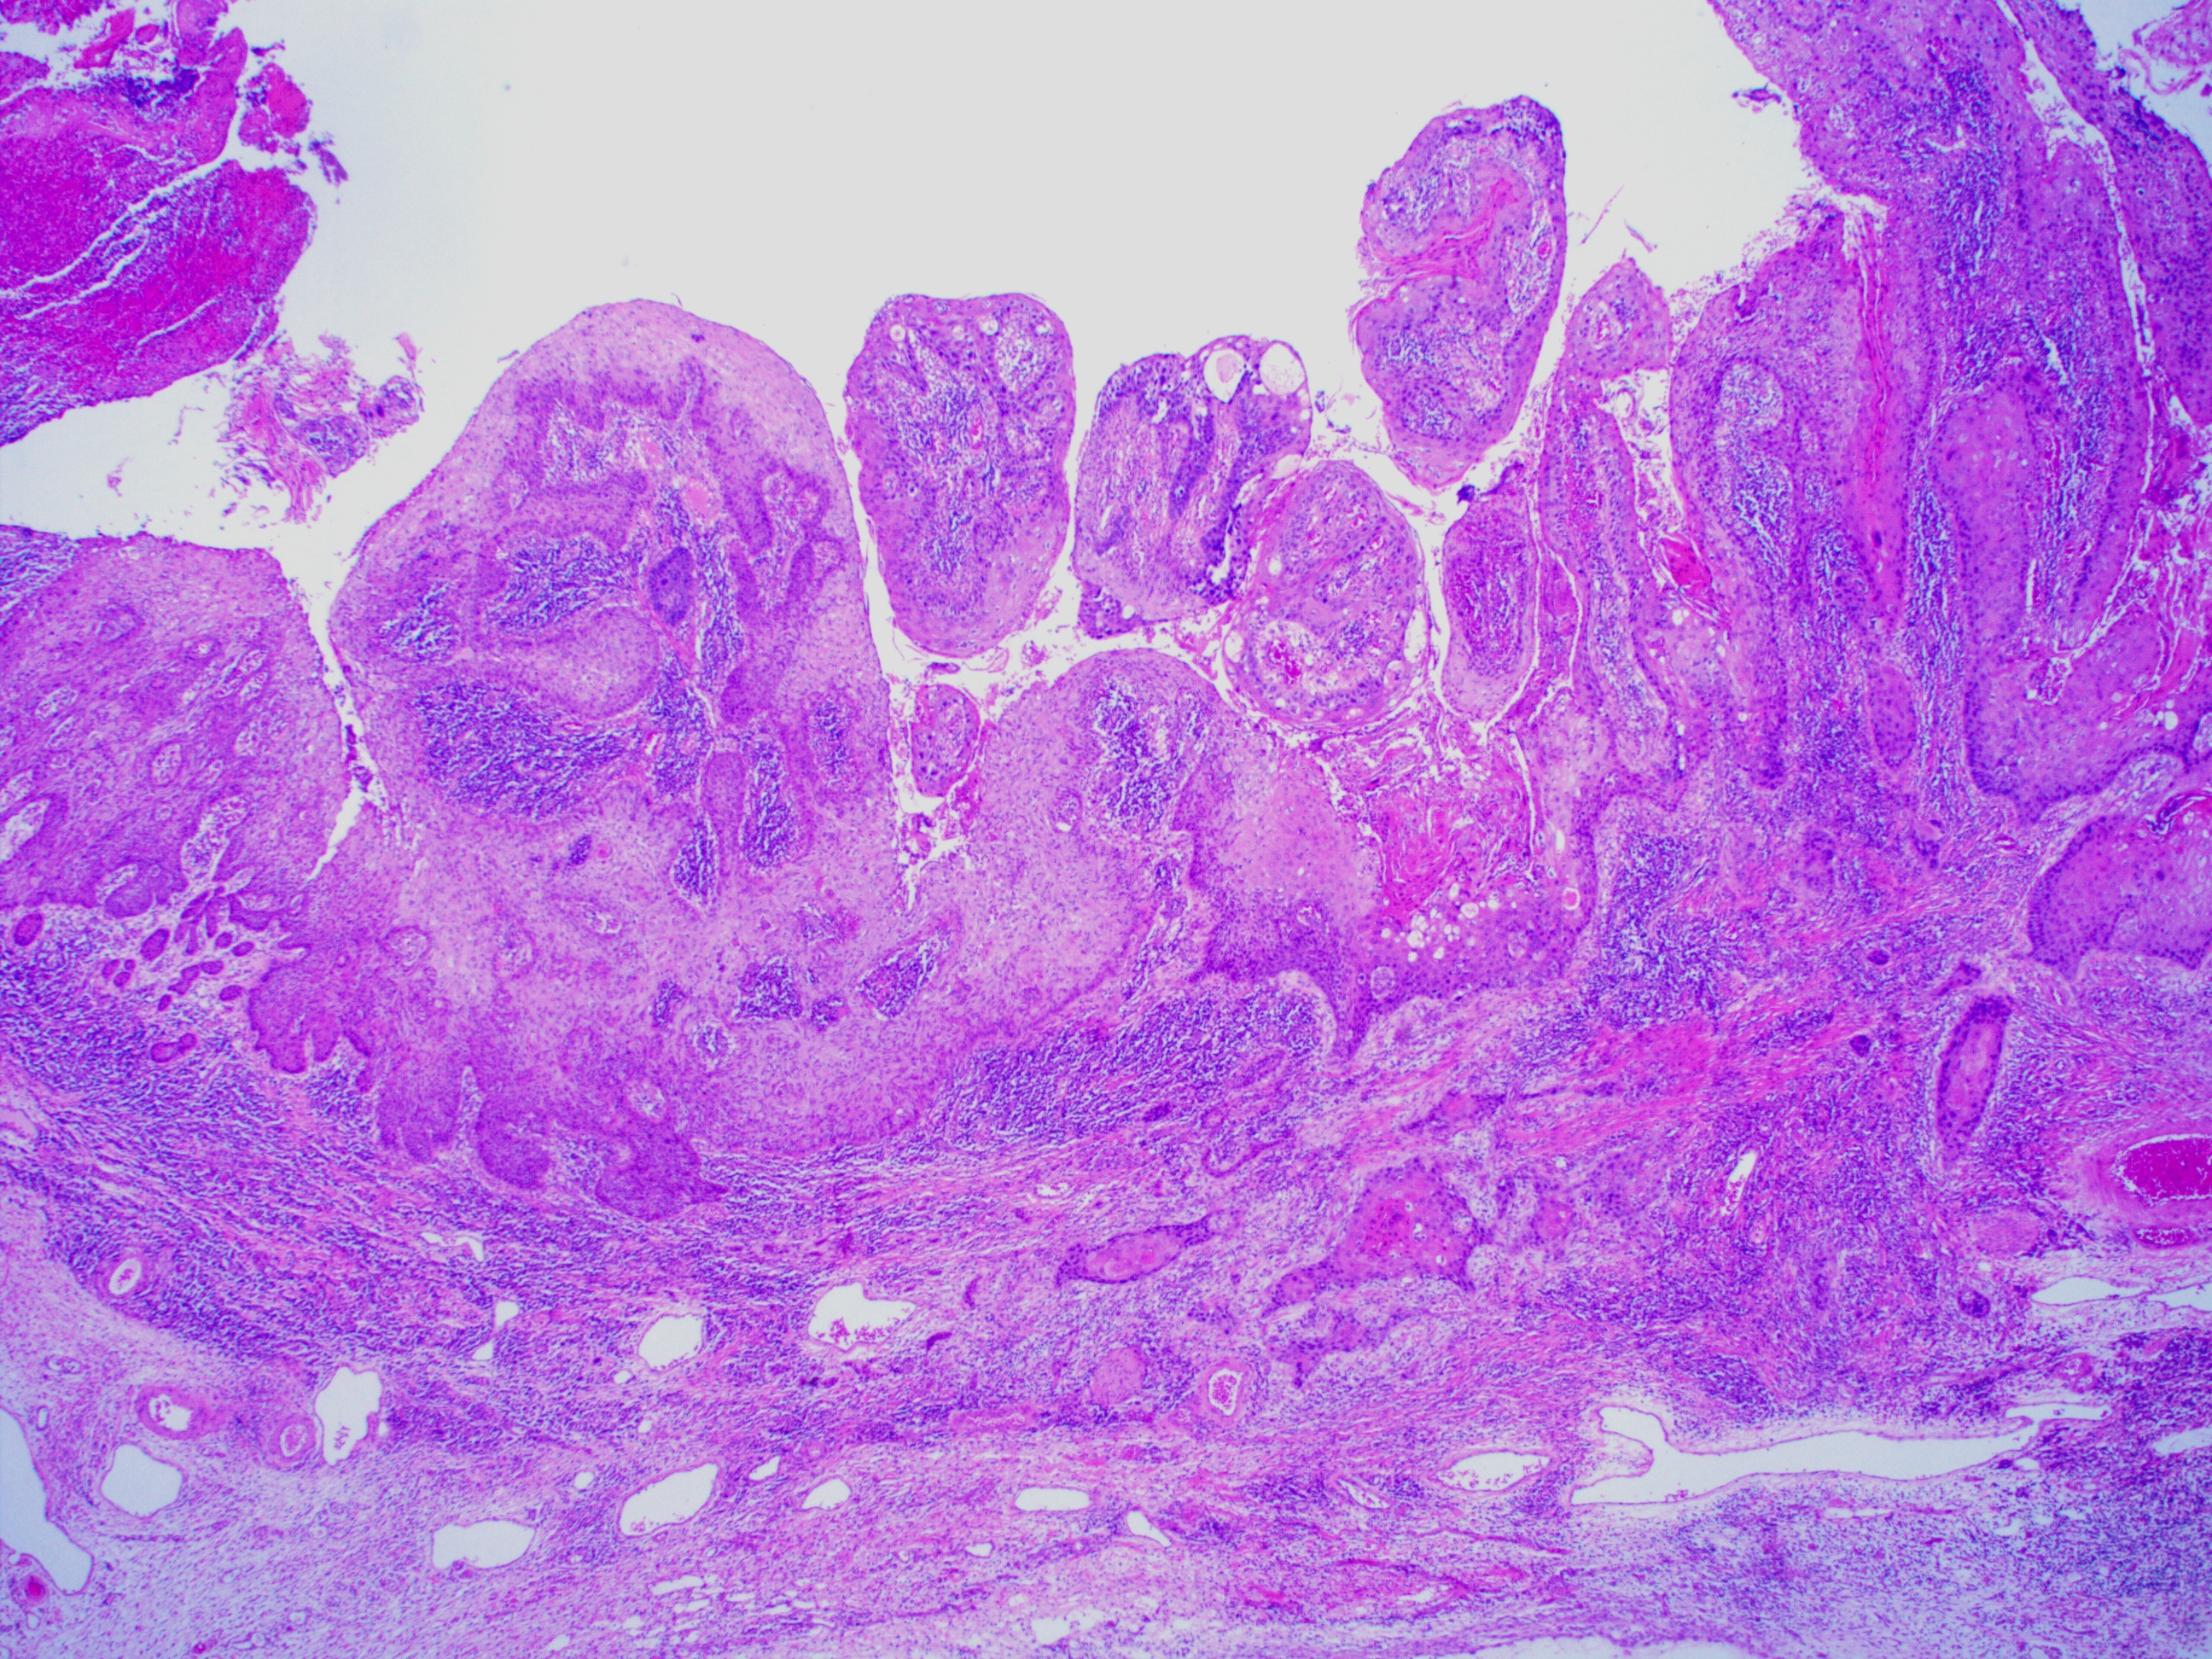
Figure 1. H&E, ×20.
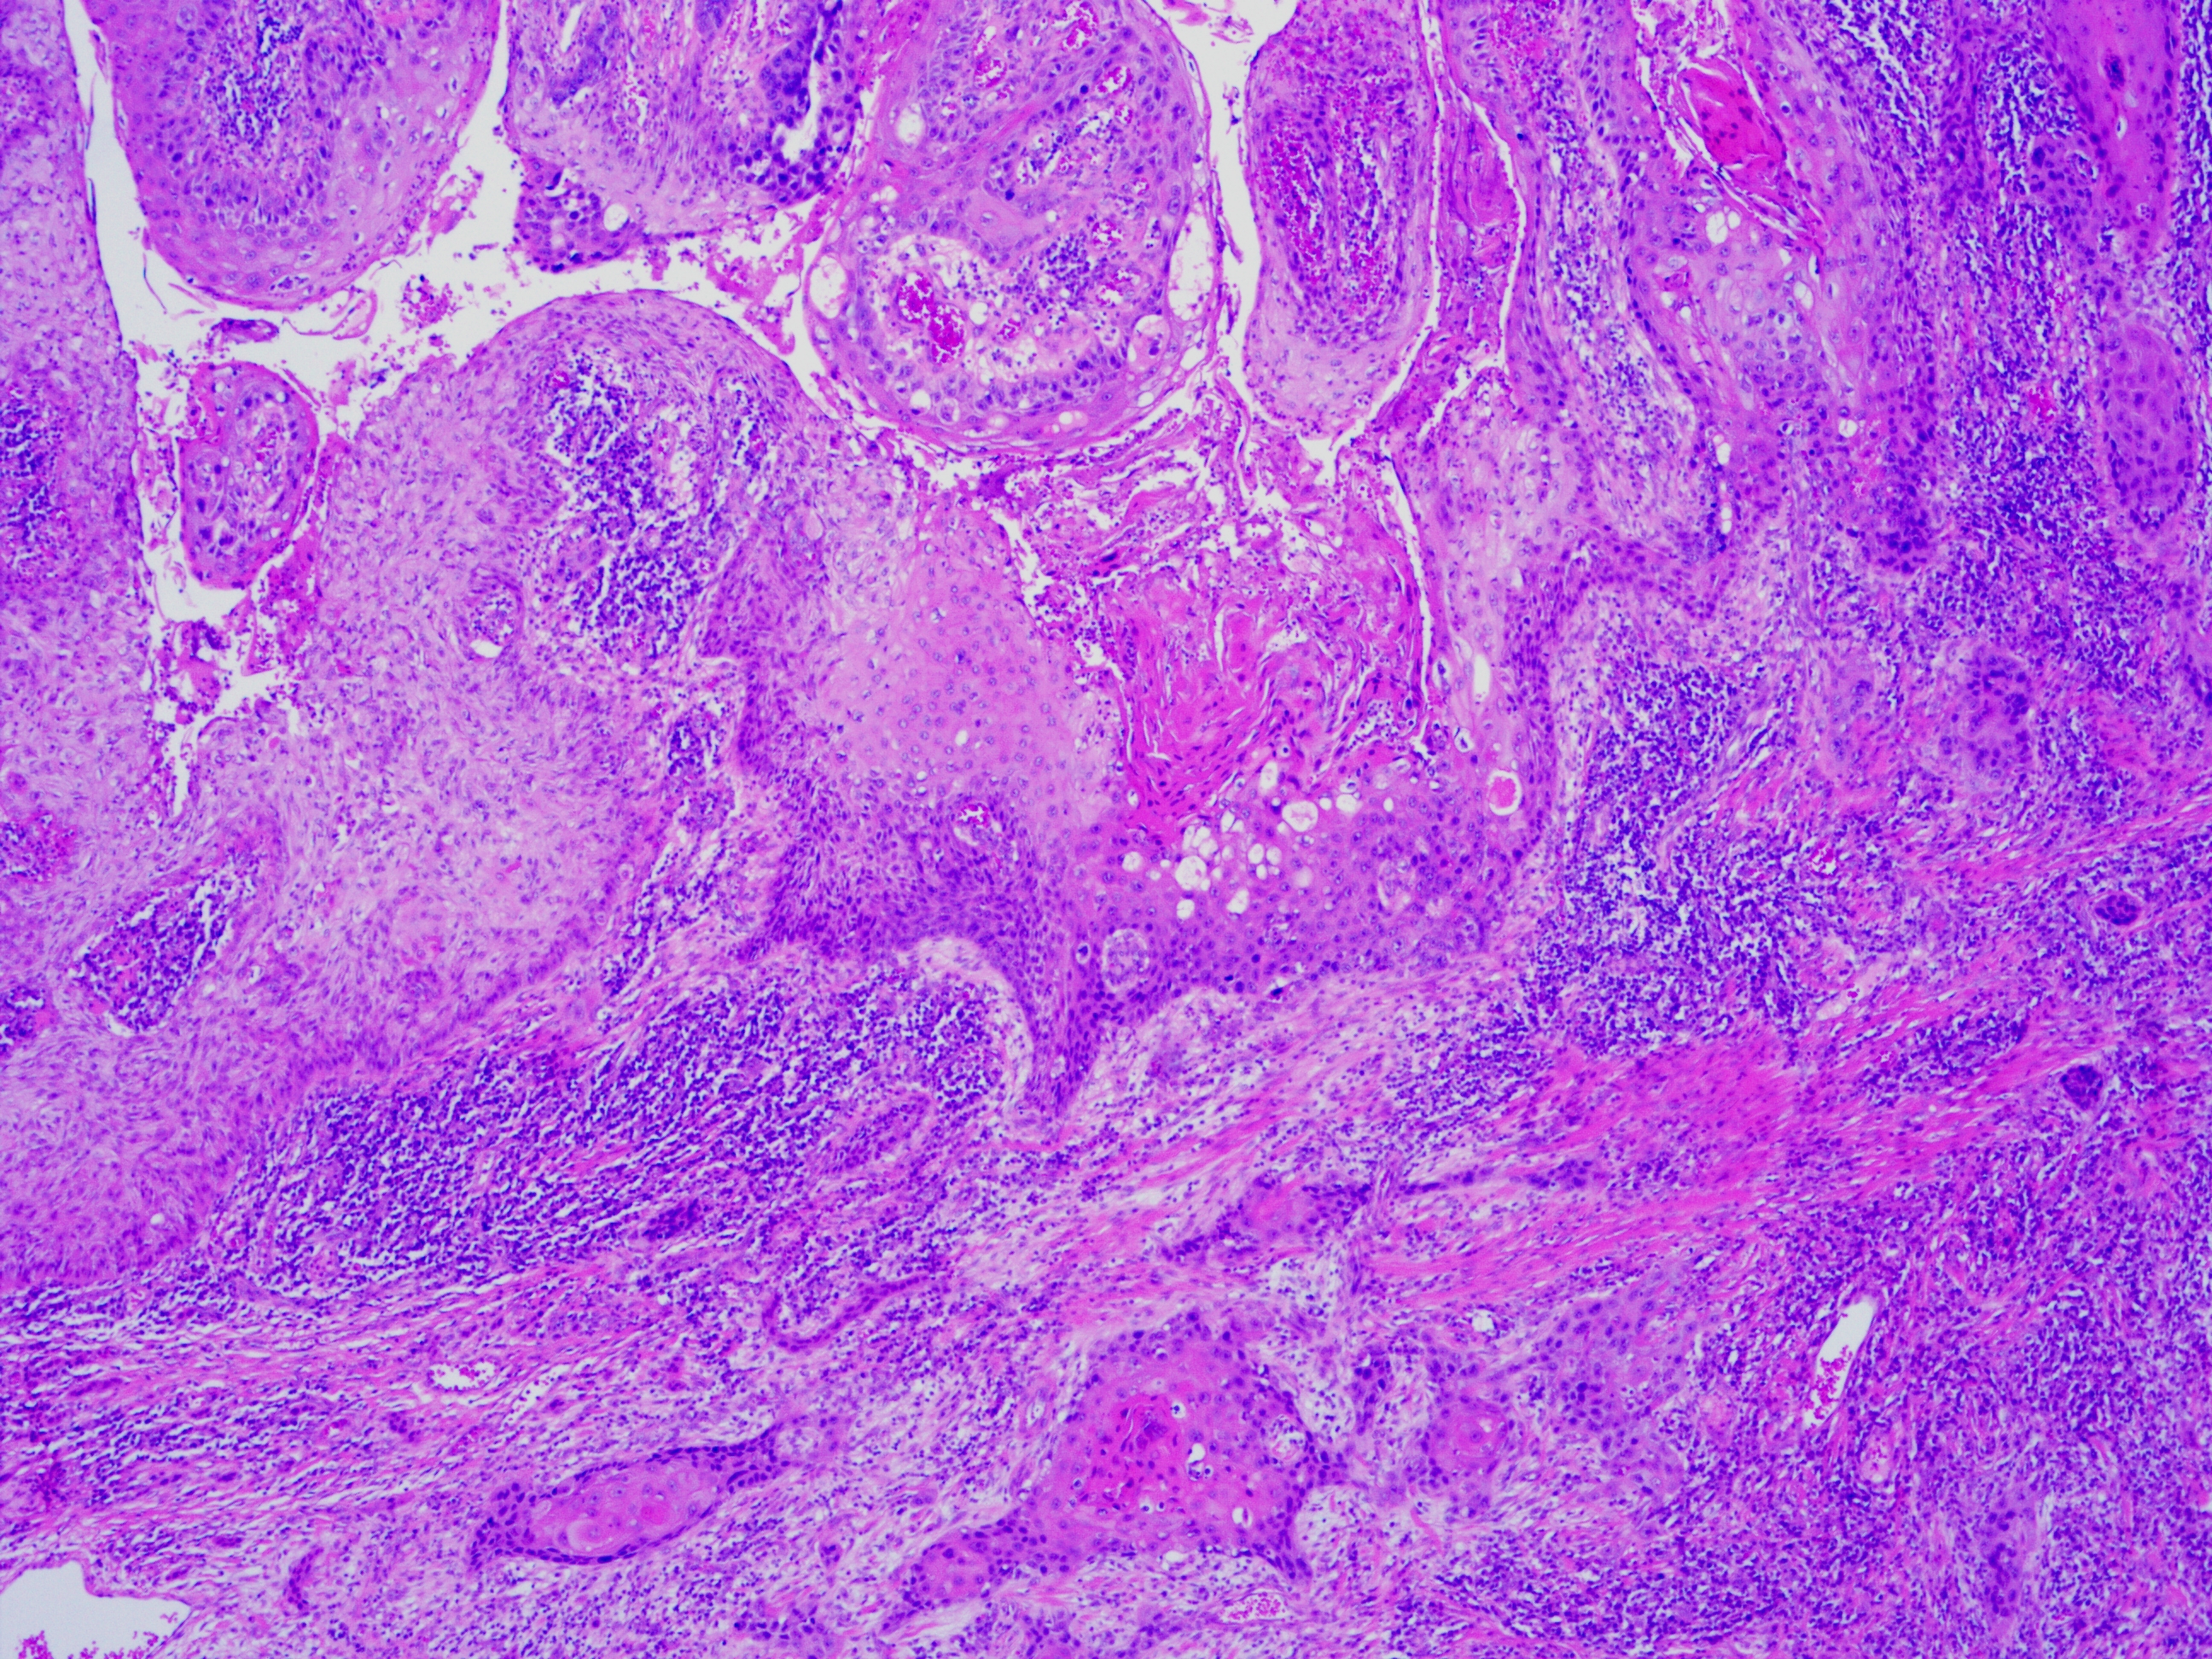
Figure 2. H&E, ×40.
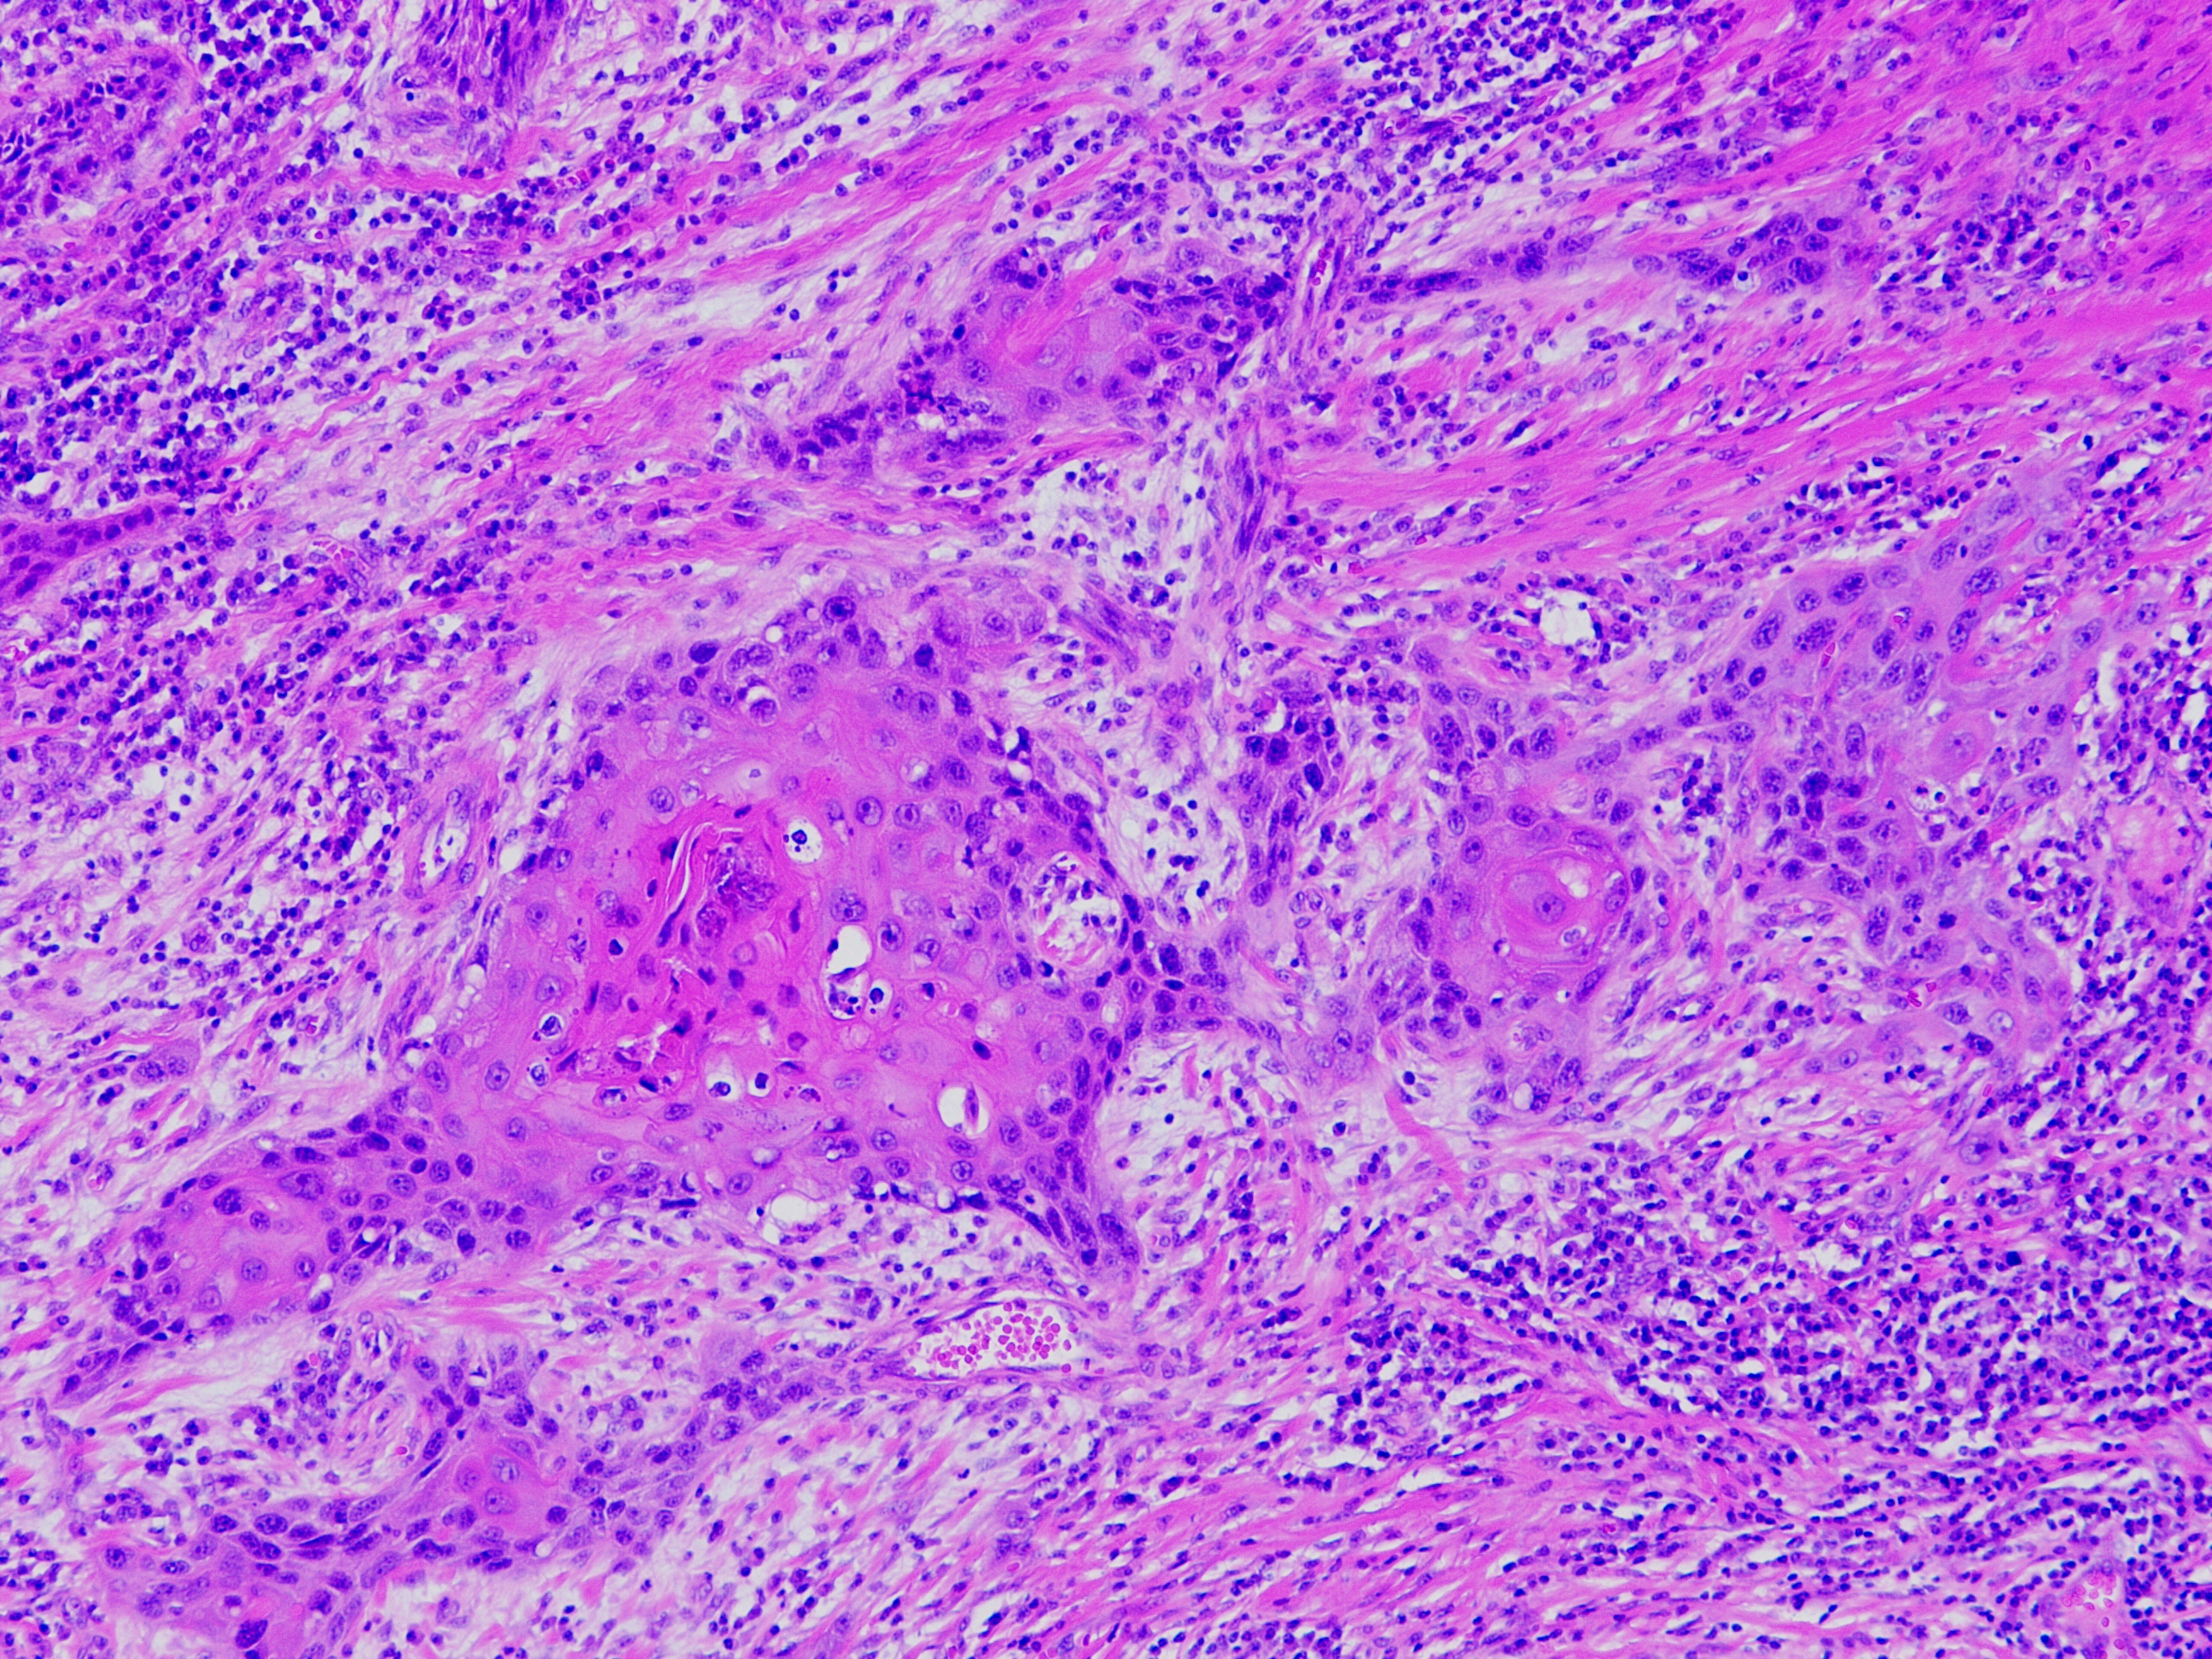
Figure 3. H&E, ×100.
H&E section from the tongue showing the core of the tumor.
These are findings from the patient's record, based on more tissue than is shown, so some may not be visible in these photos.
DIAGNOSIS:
Squamous cell carcinoma, moderately differentiated.
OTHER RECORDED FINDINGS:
The record does not list vascular invasion, perineural invasion or lymph node metastasis. The surgical margin was recorded as clear of tumor.